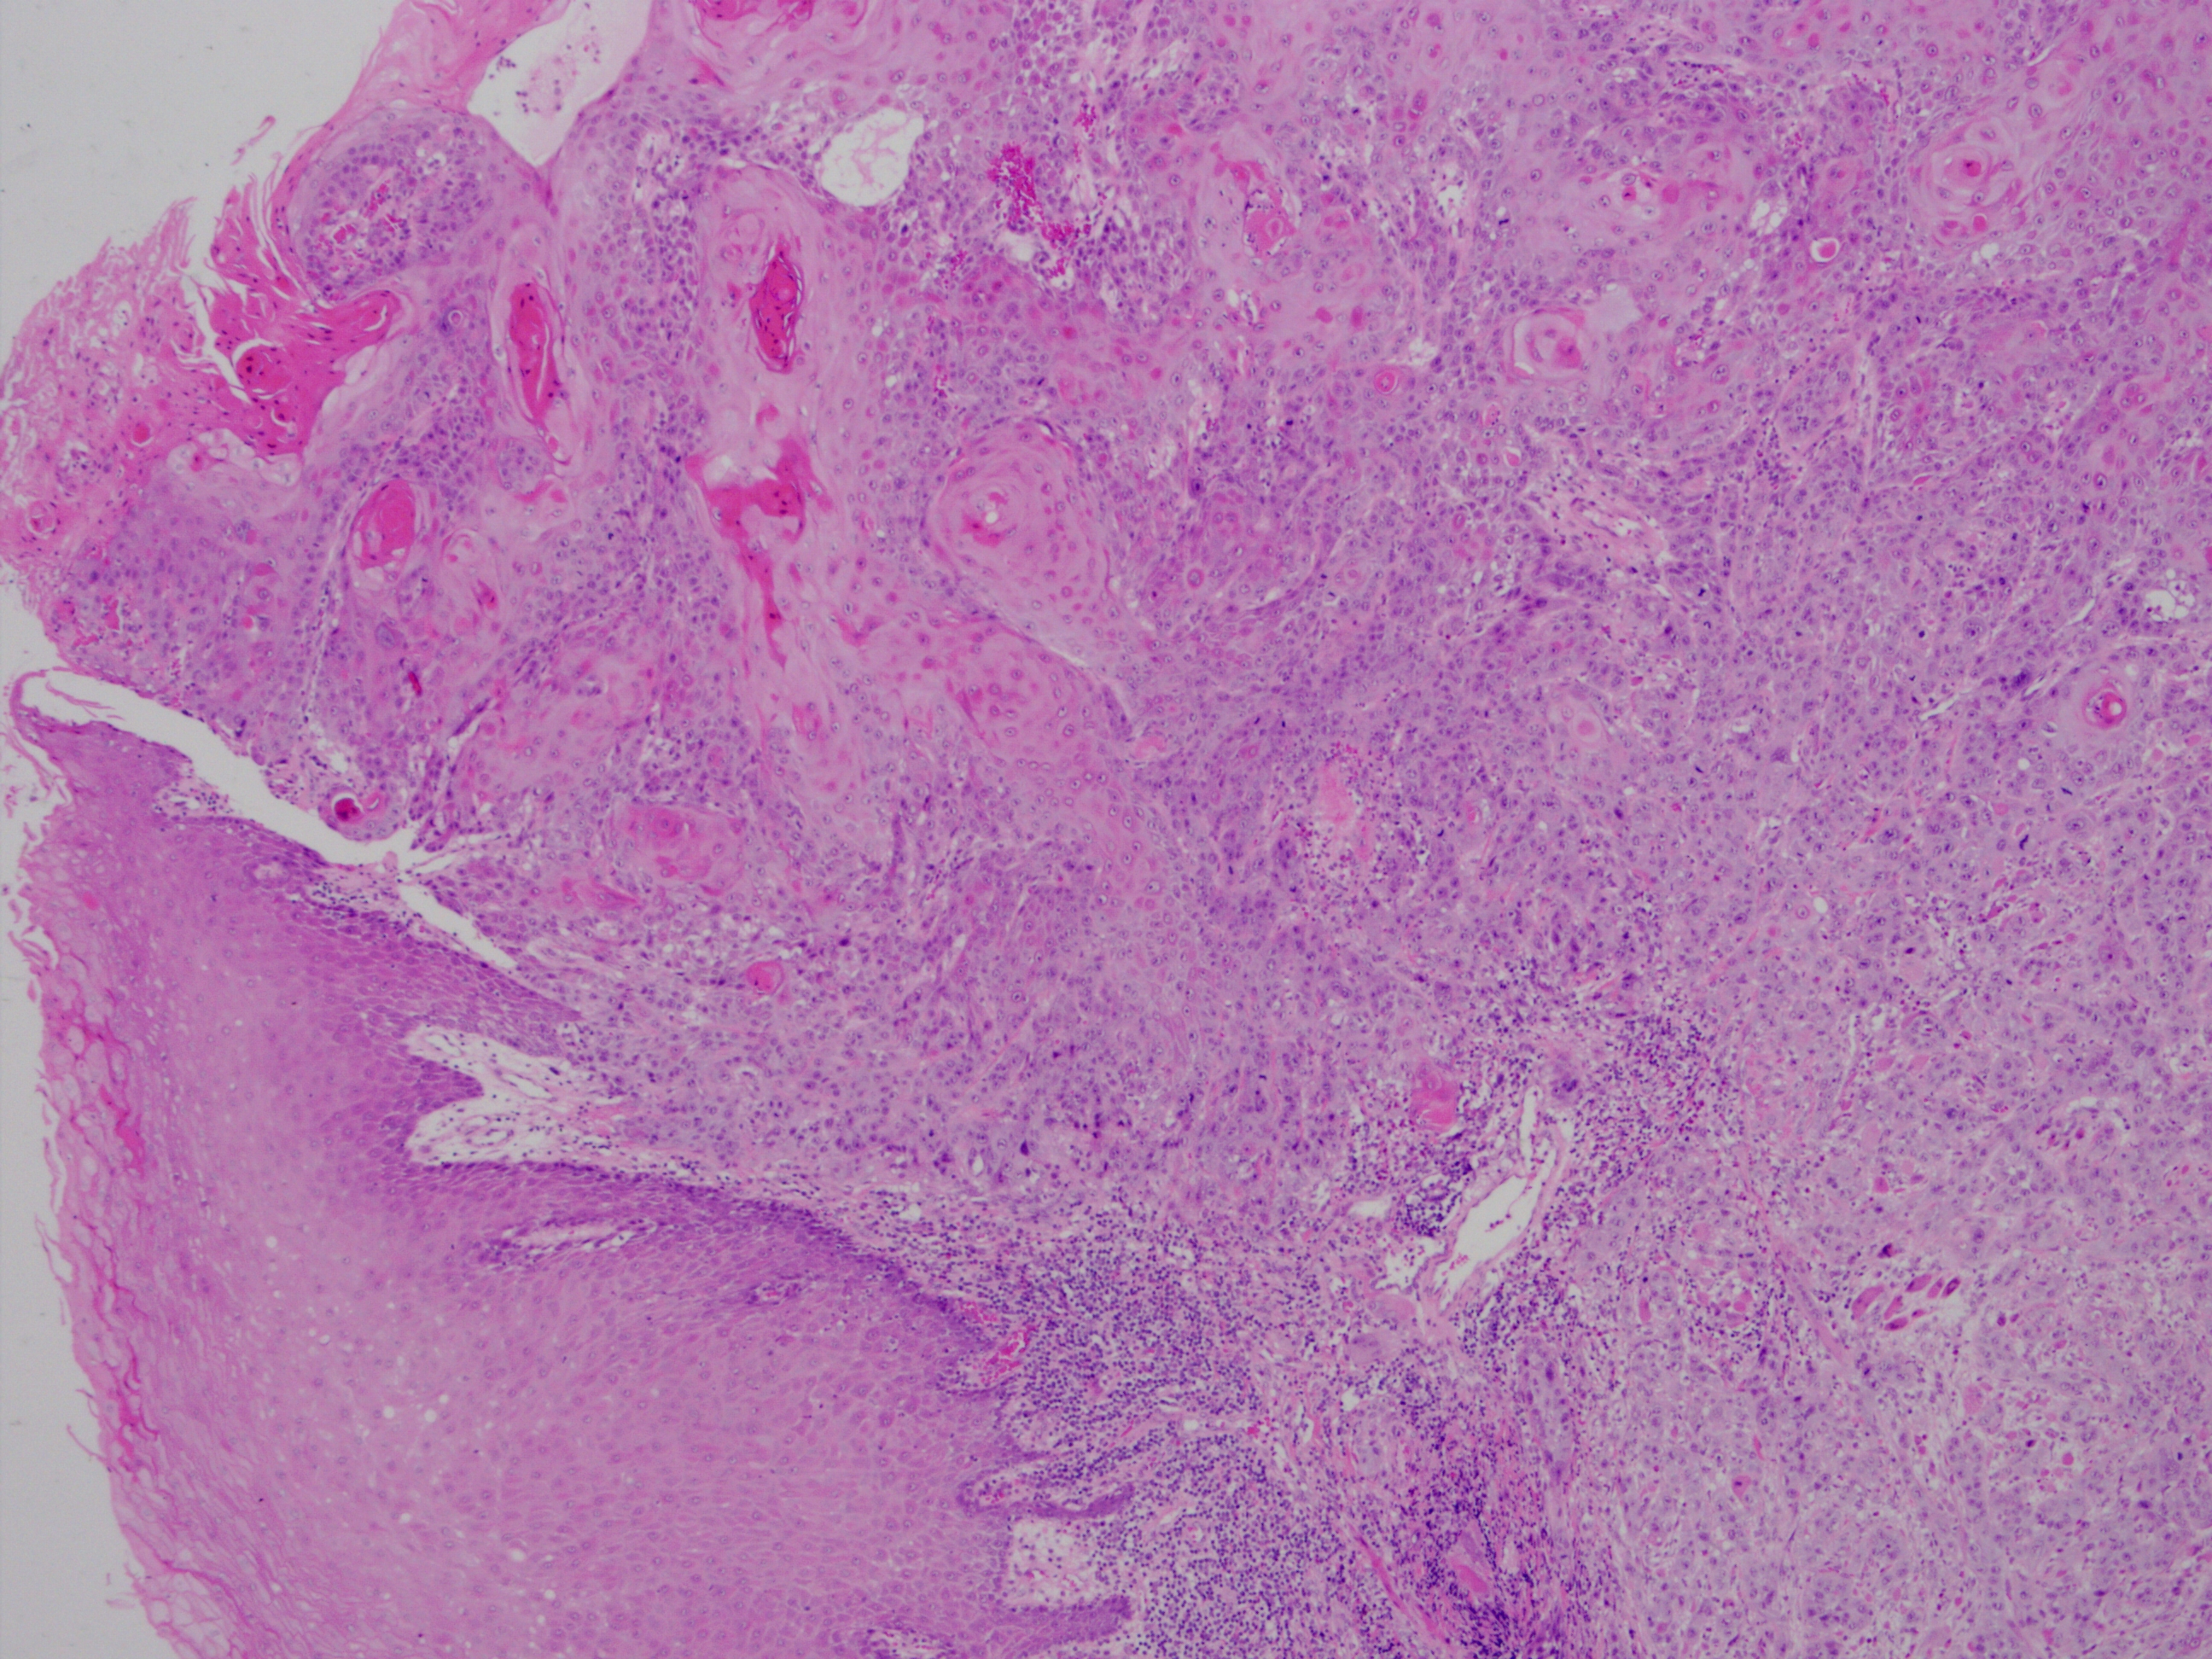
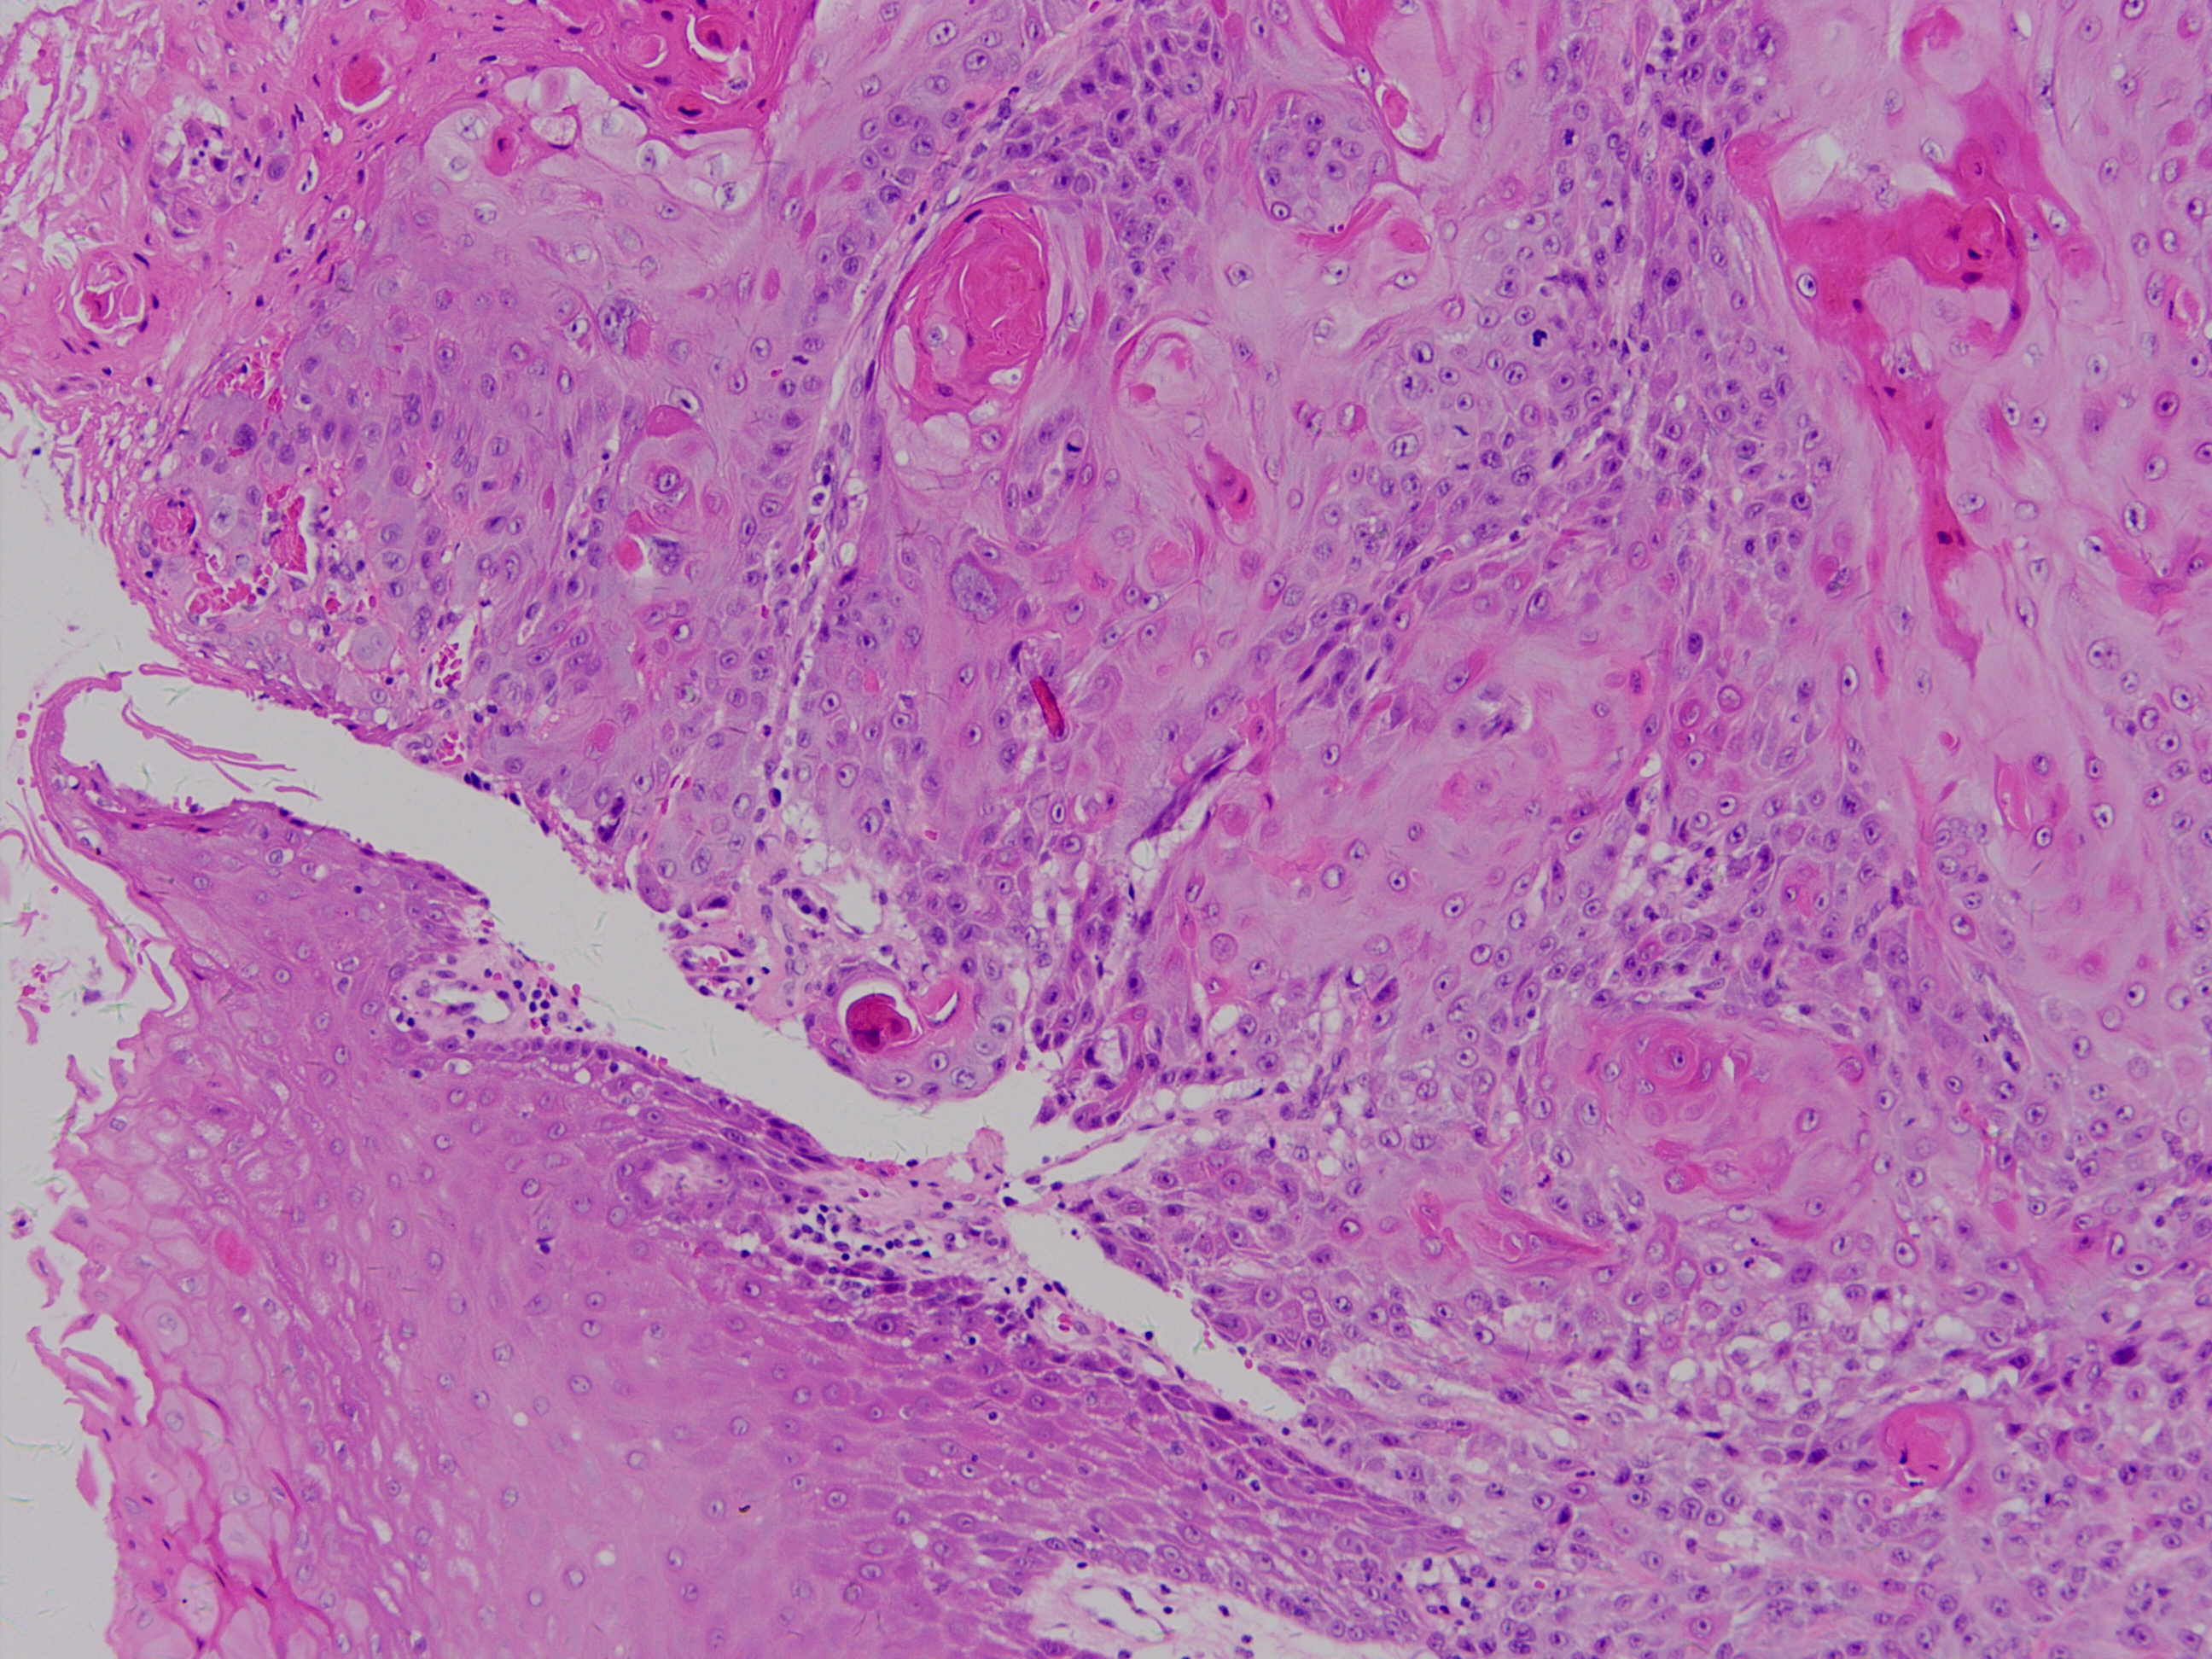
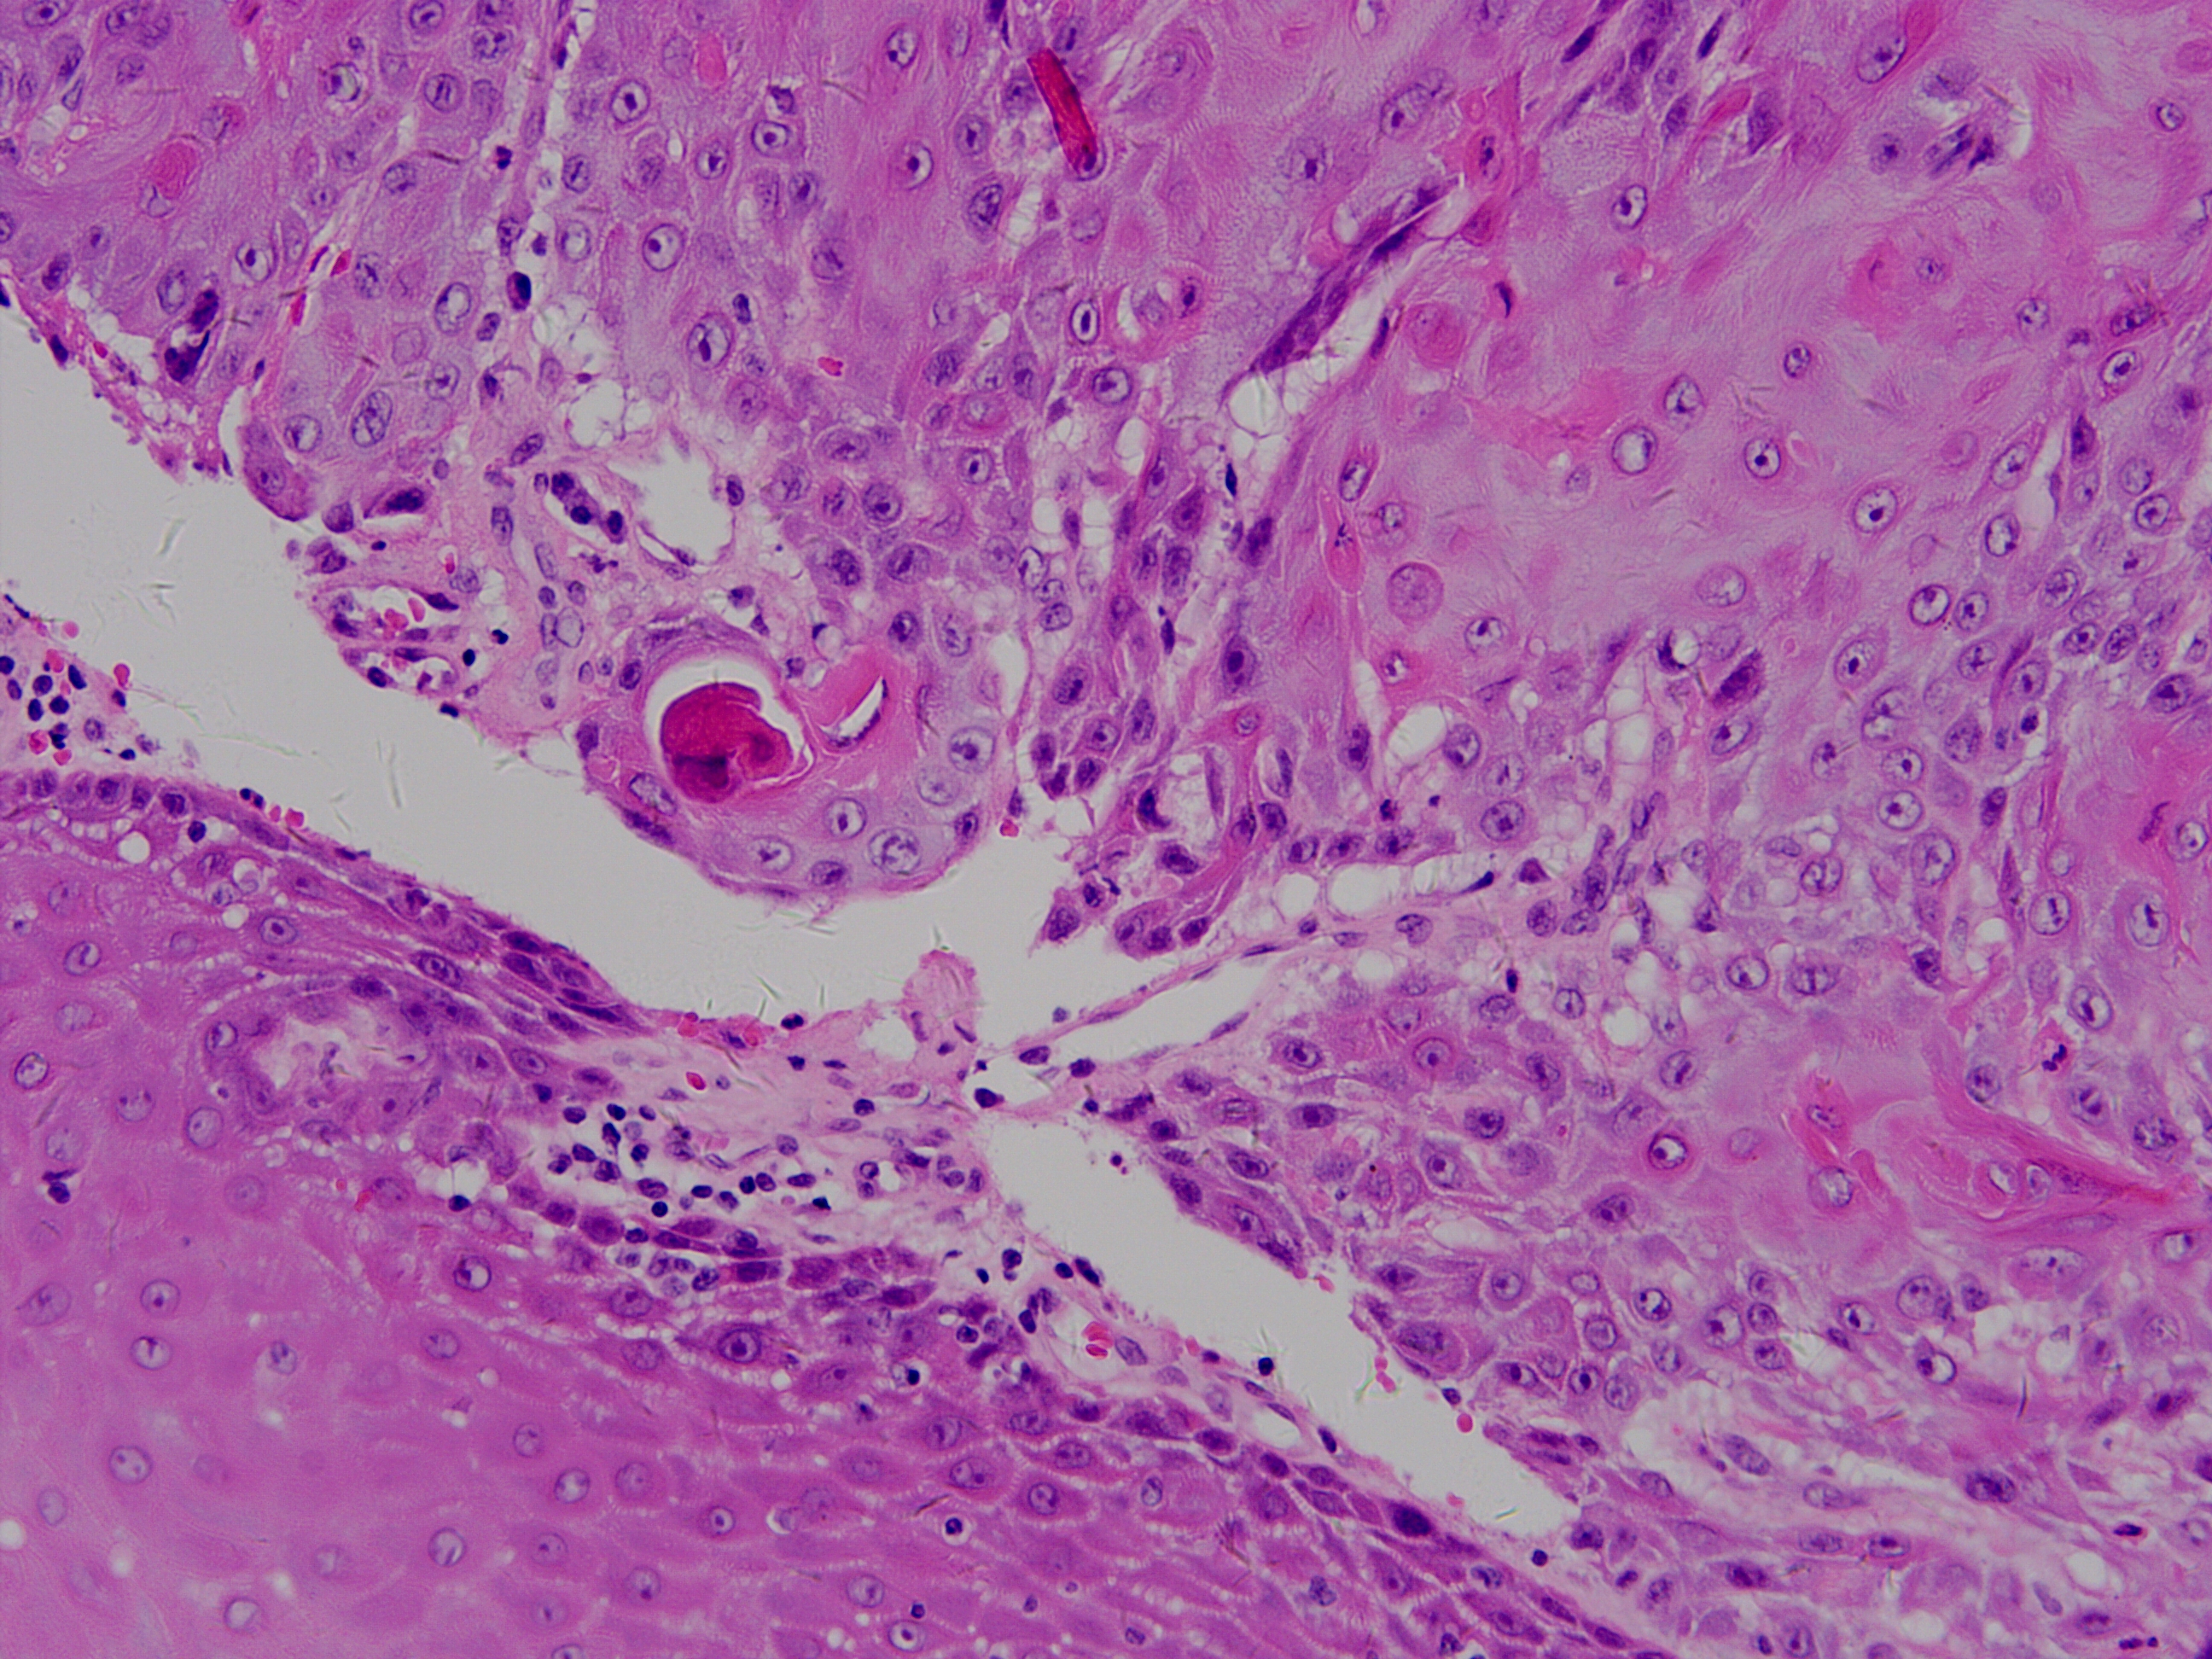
H&E section from the tongue showing the lesion at ×40, ×100 and ×200, in that order.
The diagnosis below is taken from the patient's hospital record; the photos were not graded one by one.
The recorded diagnosis is moderately differentiated squamous cell carcinoma (G2).